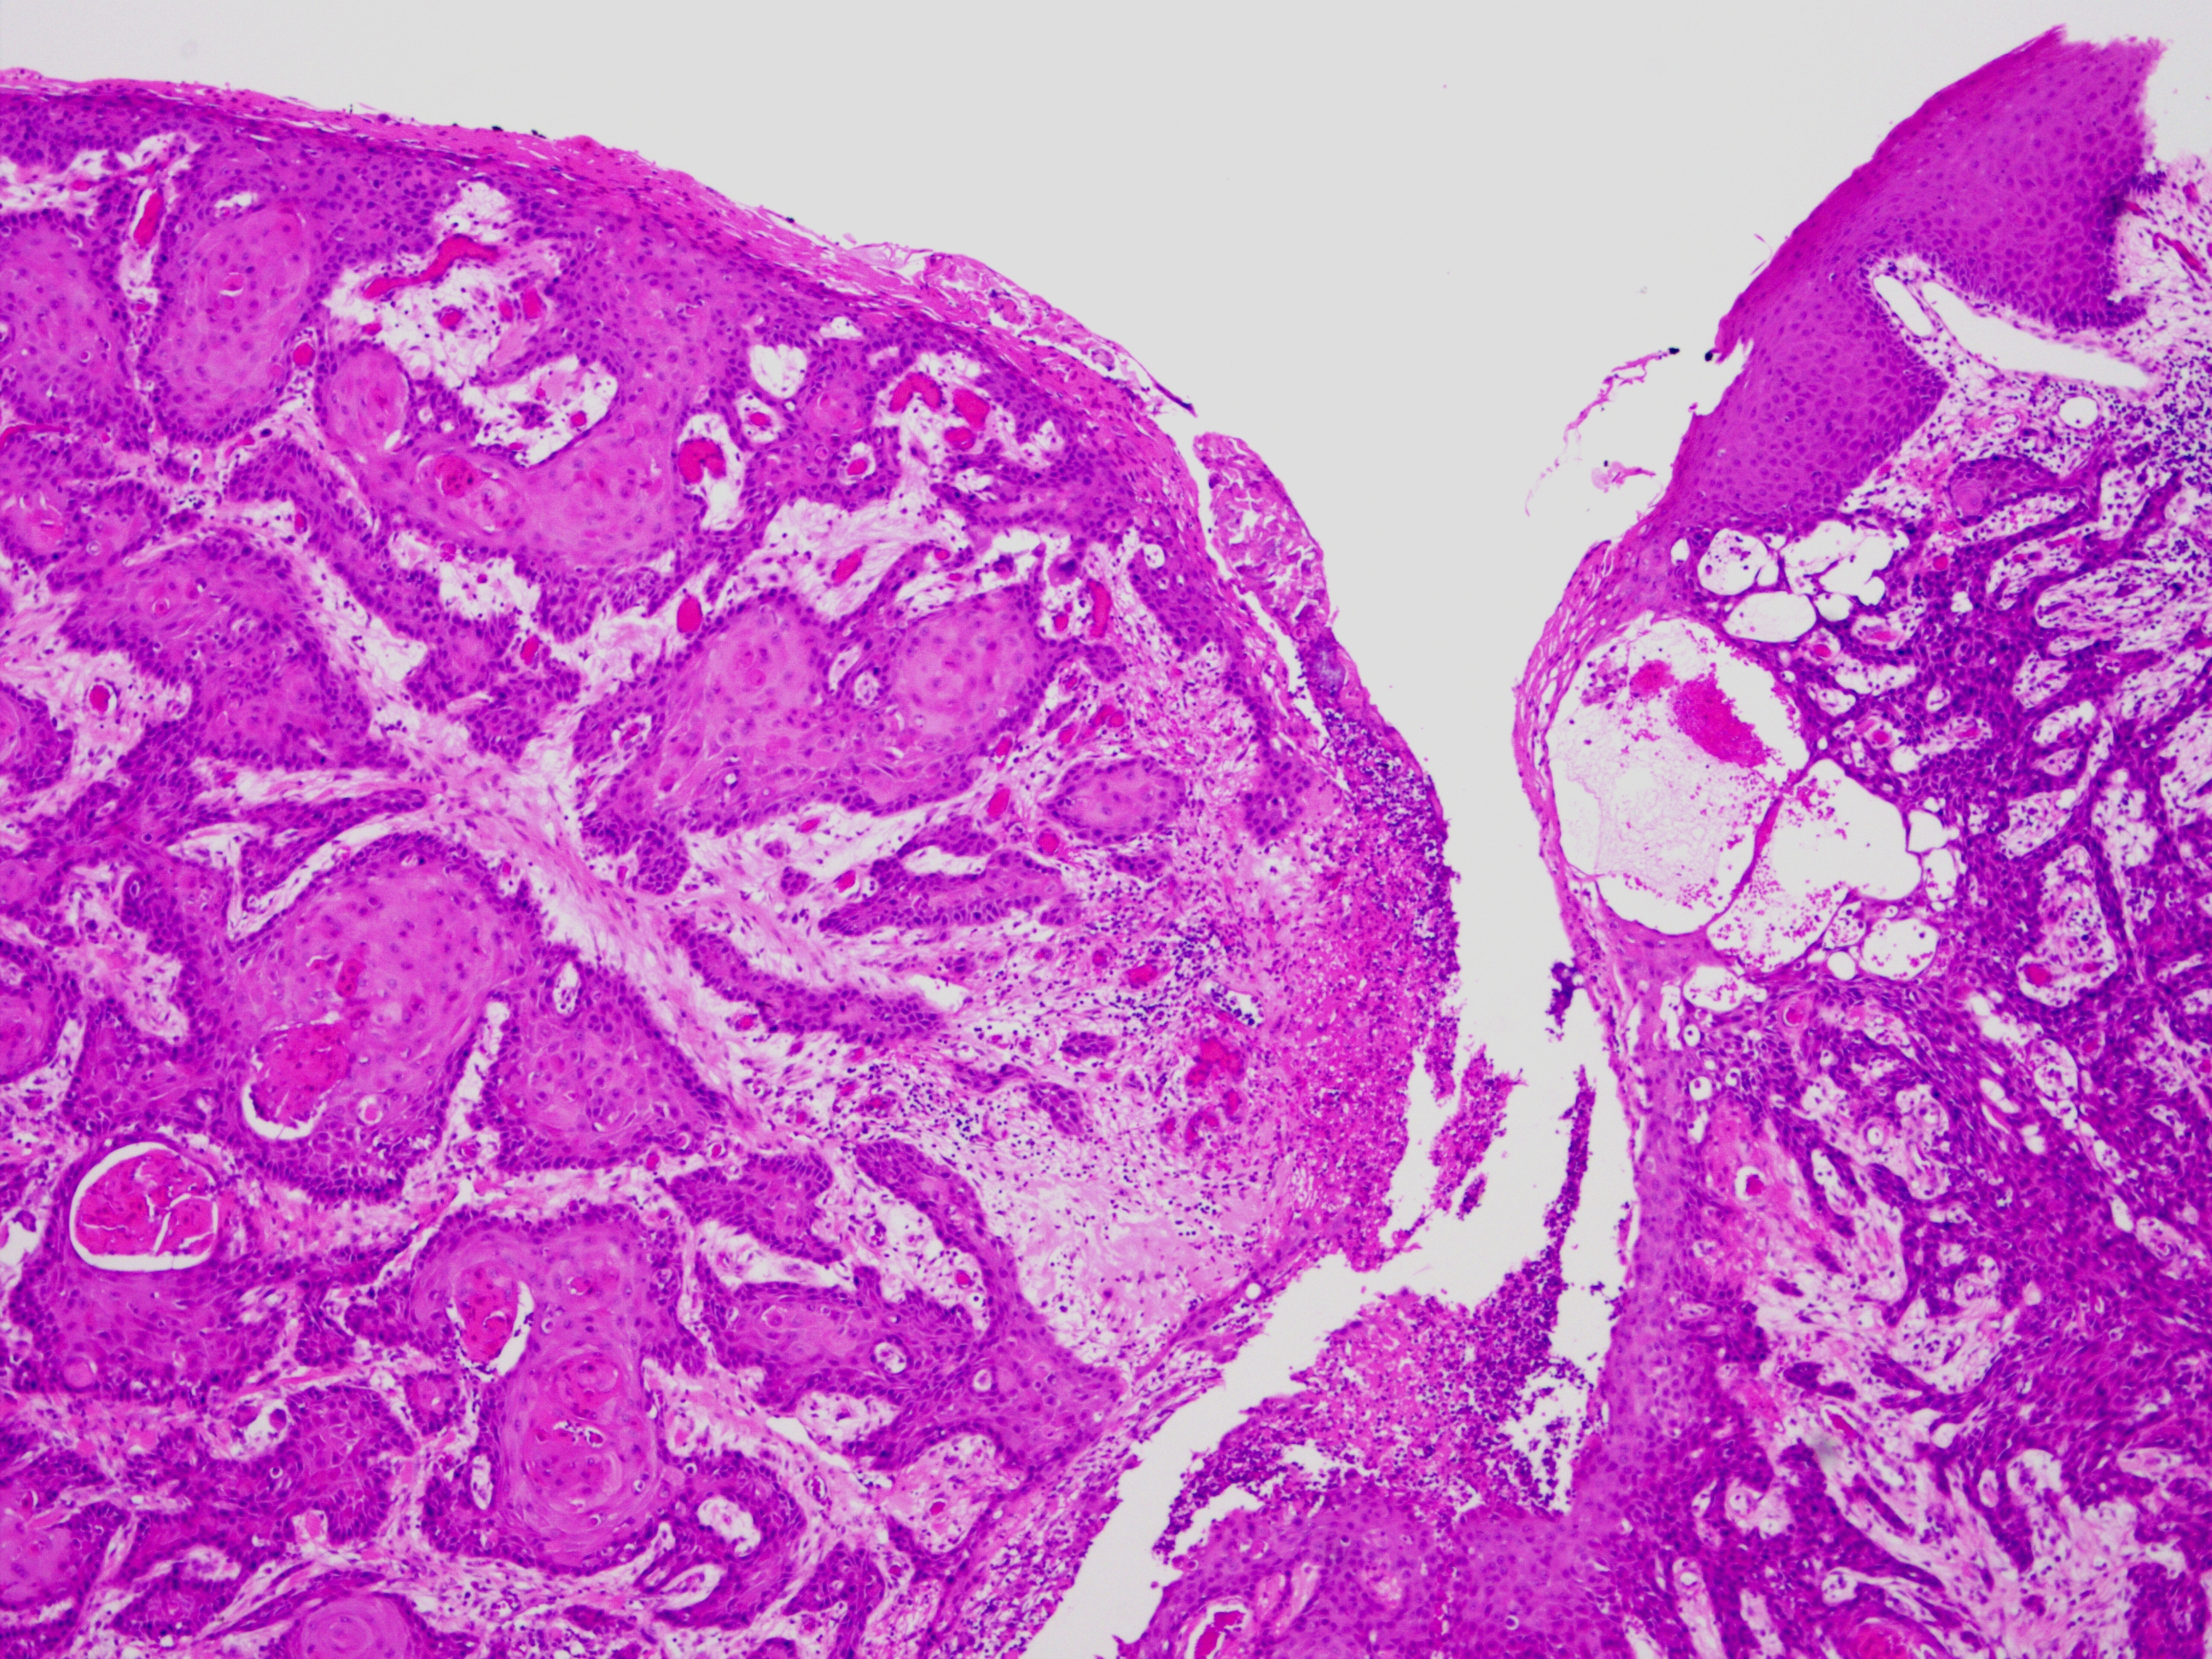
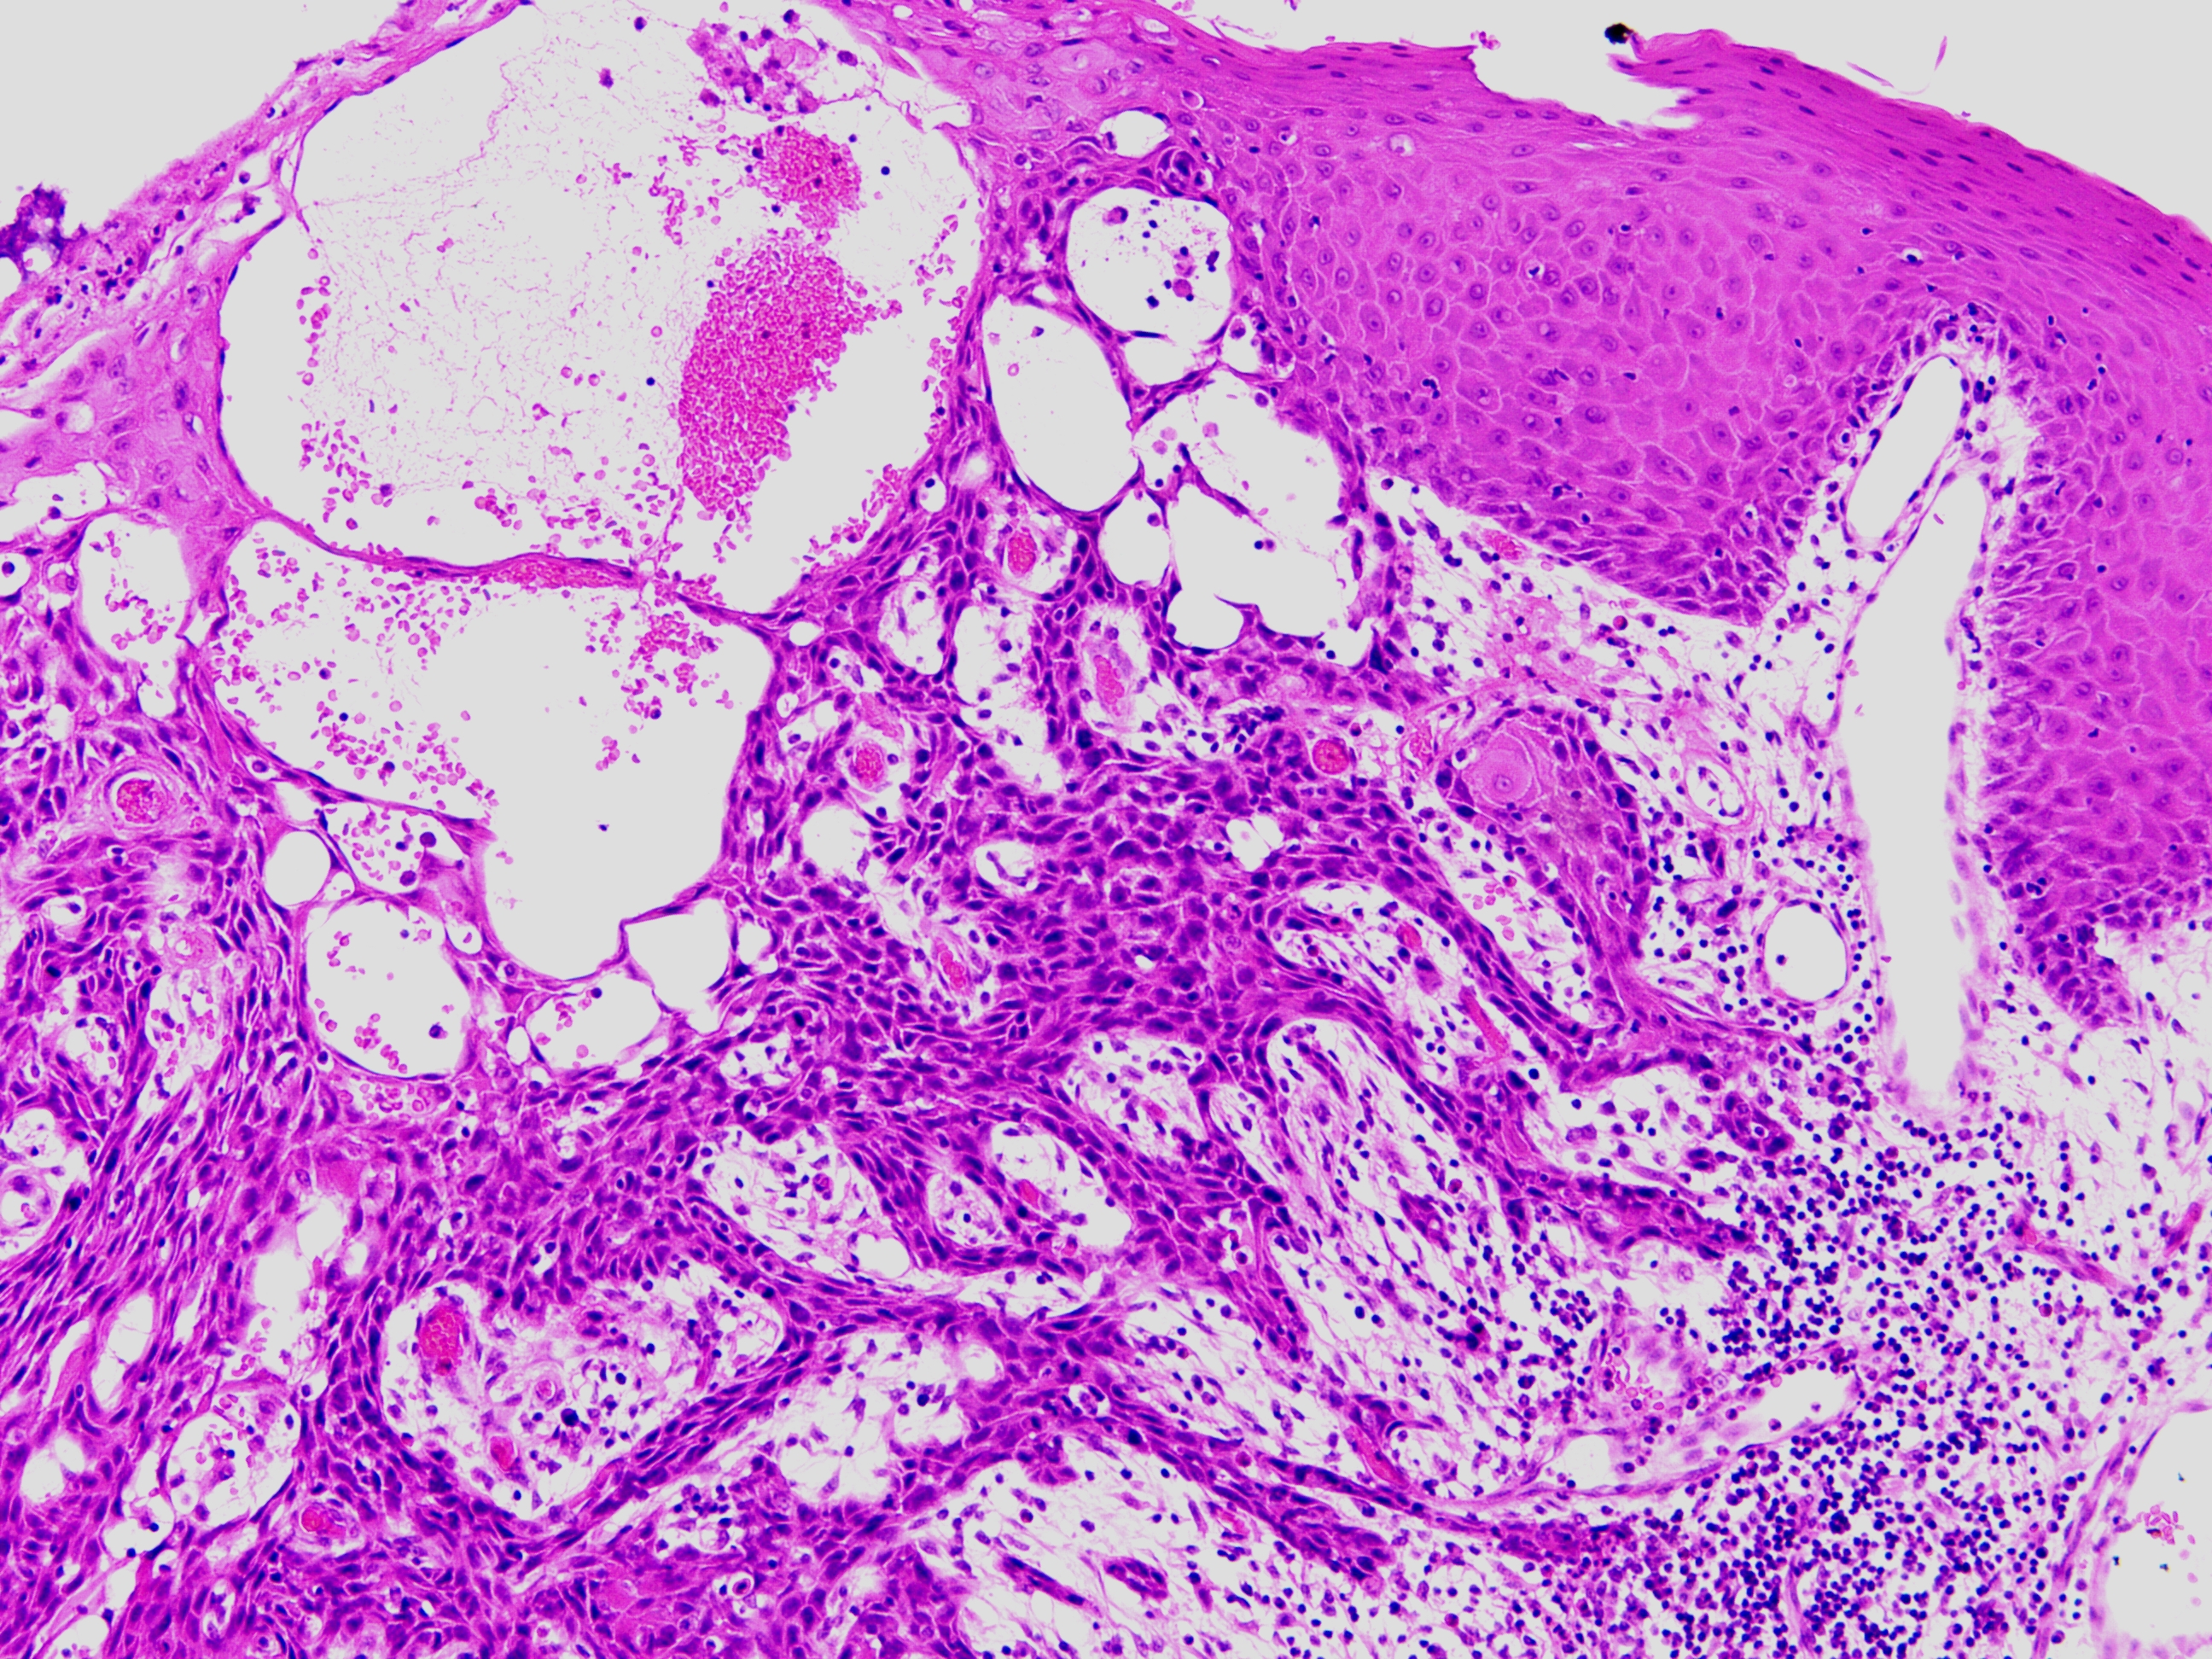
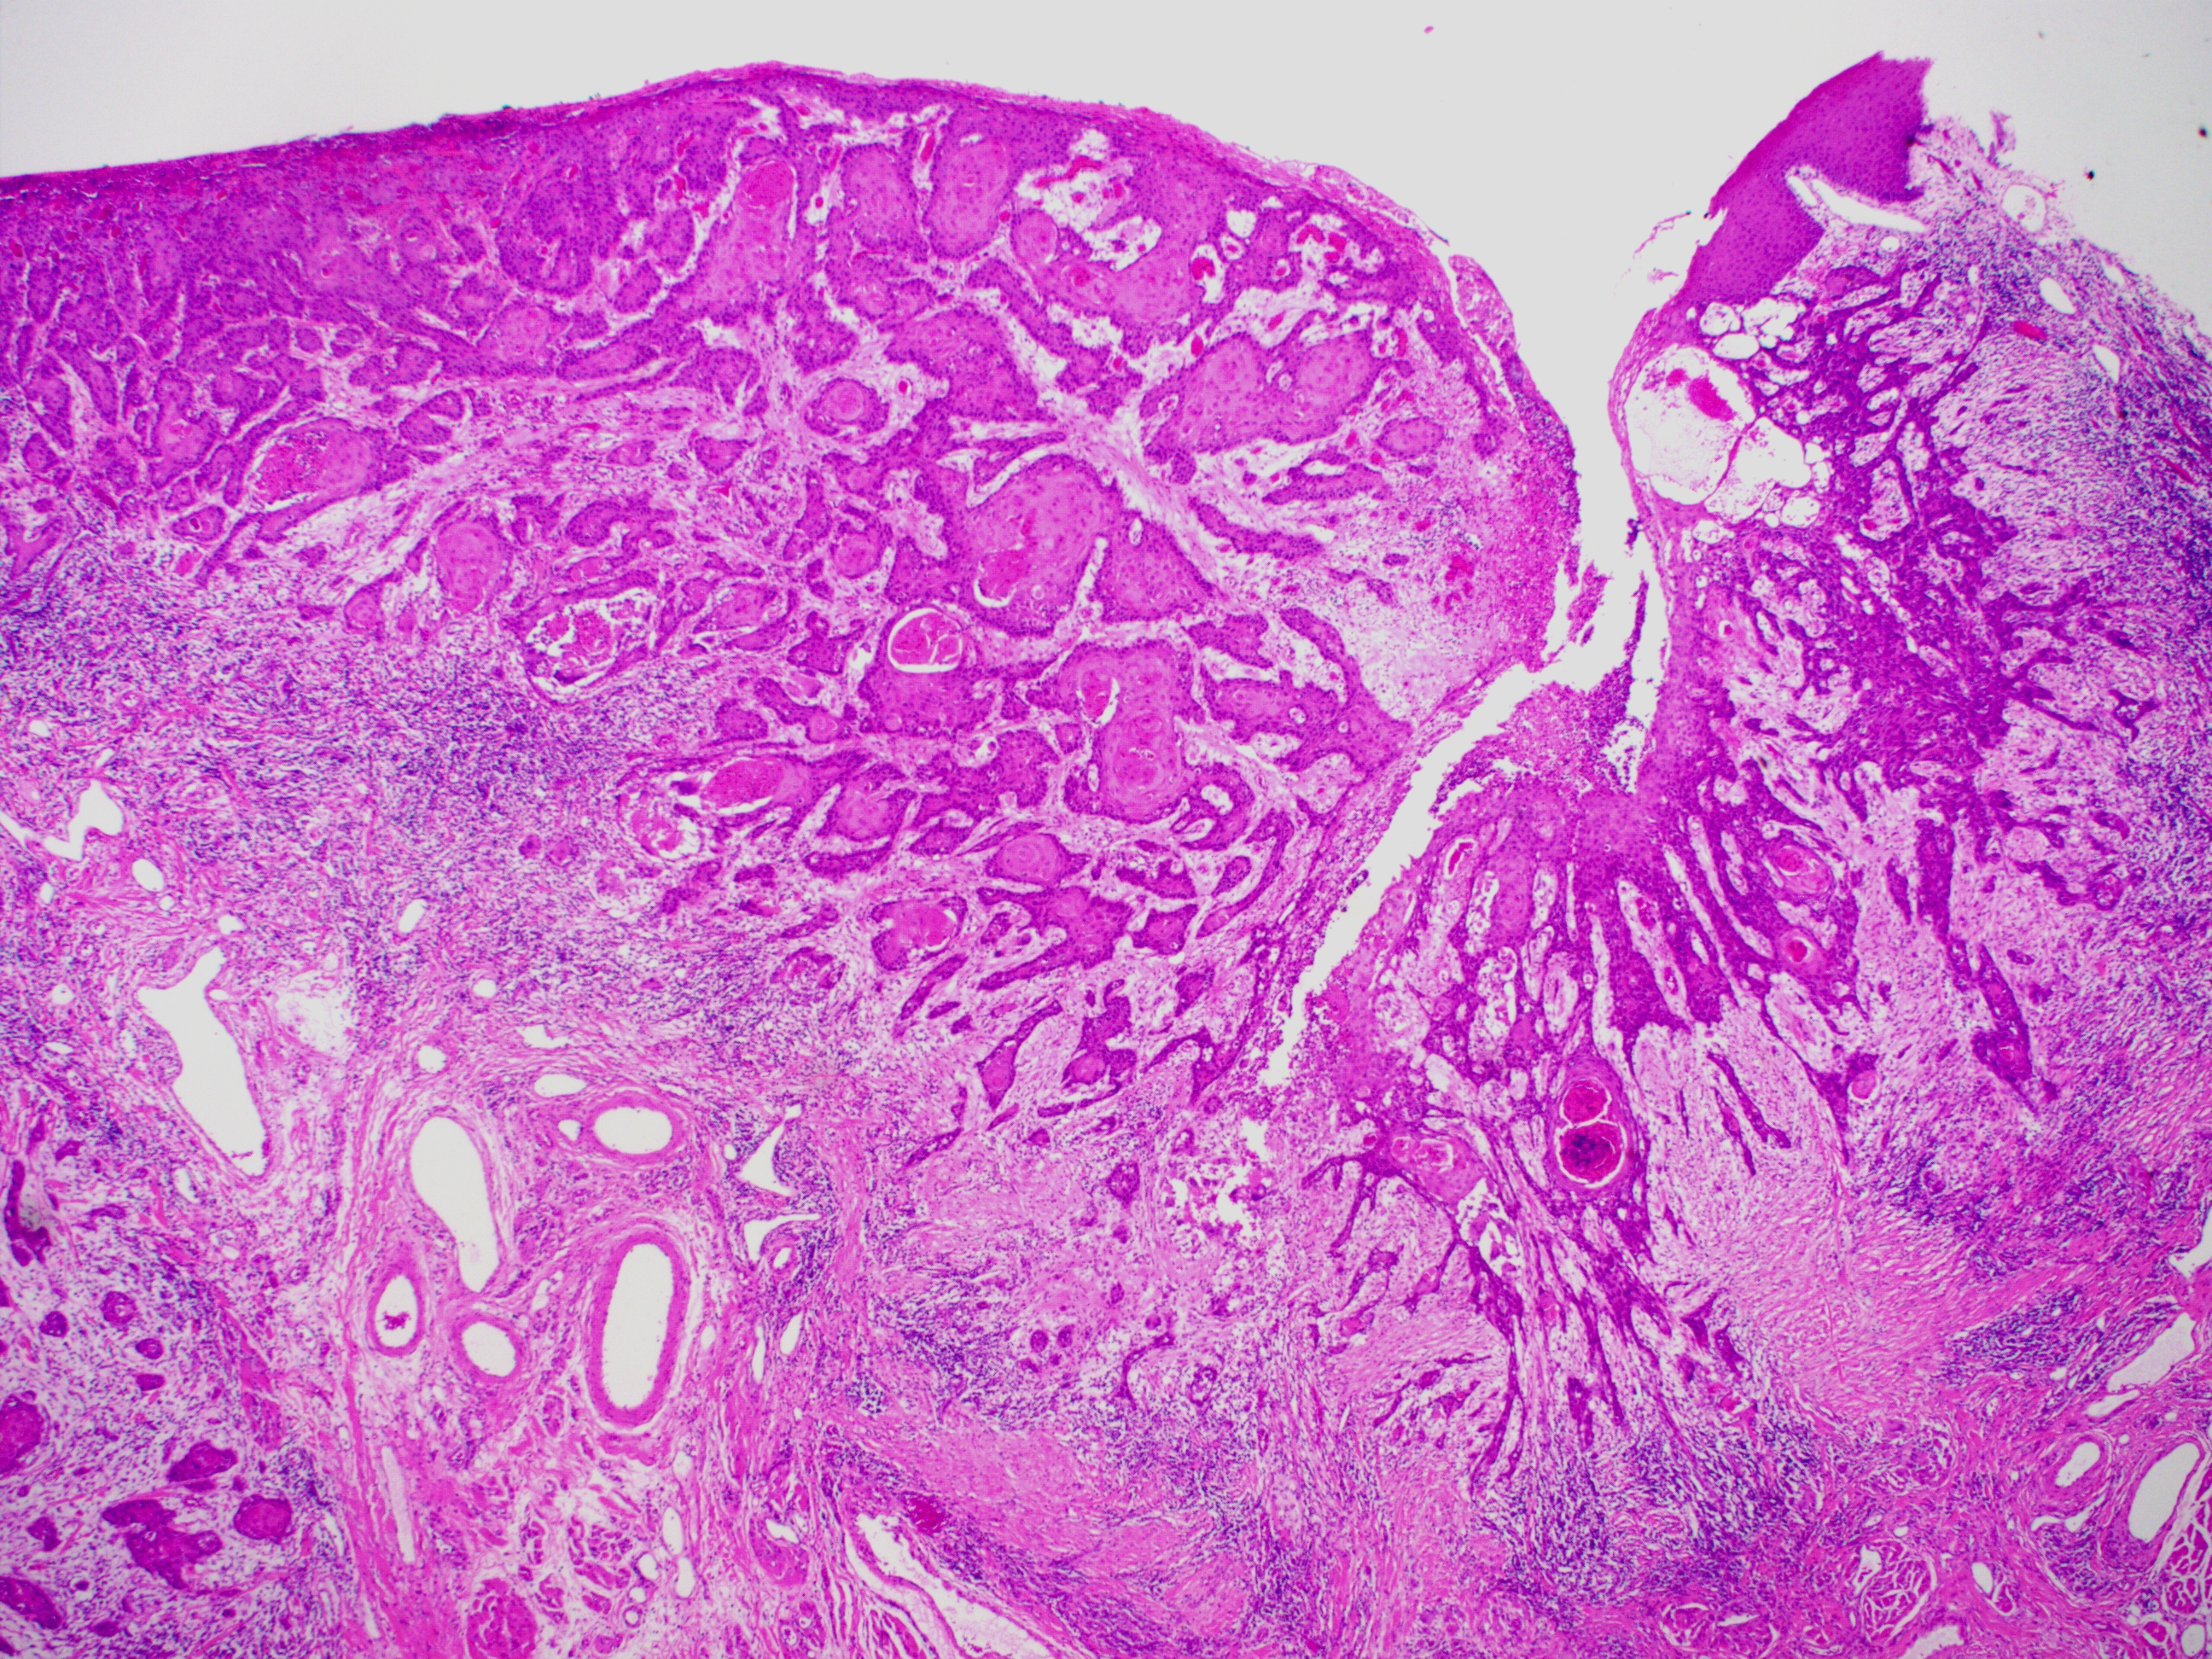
Hematoxylin and eosin section from the inner cheek, with the lesion photographed through the microscope at total magnifications of 40×, 100× and 20×, in that order.
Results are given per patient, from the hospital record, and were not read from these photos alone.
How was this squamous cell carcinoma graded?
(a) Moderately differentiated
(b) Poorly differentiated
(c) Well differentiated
Well differentiated (option c).
There is no record of vascular invasion, perineural invasion or lymph node metastasis. The record gives the surgical margin as clear of tumor.